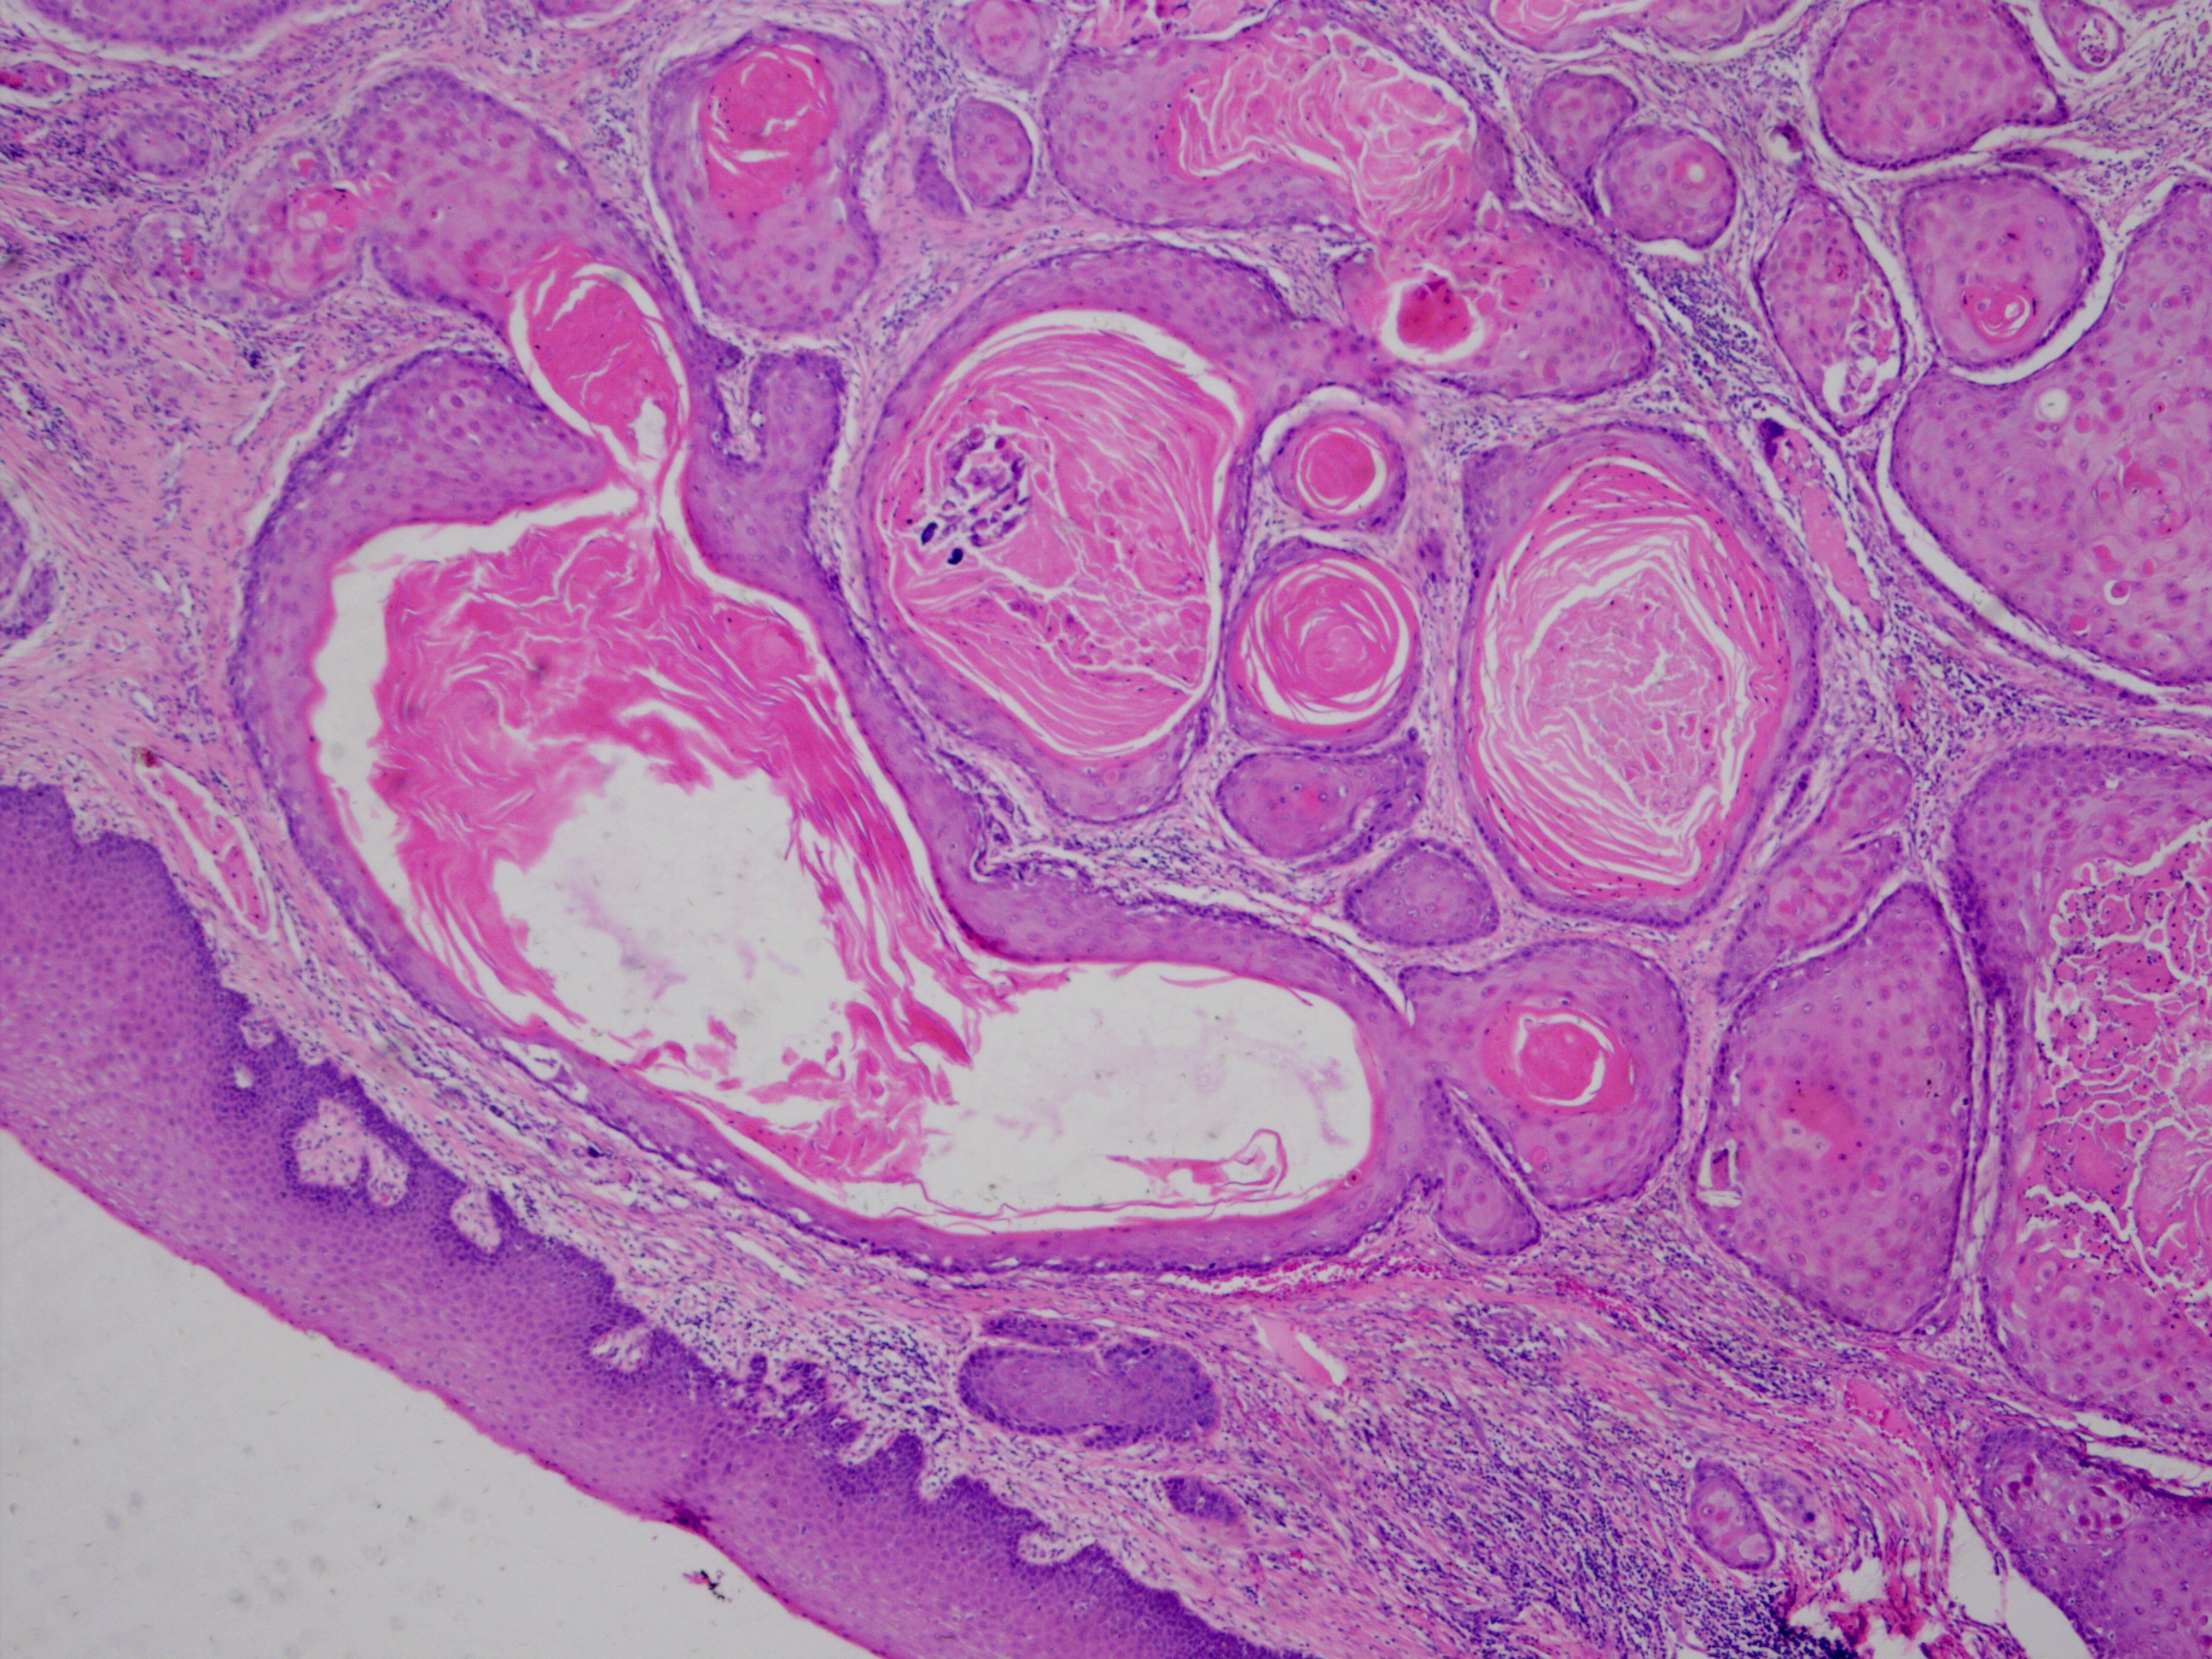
Figure 1. H&E, original magnification x40.
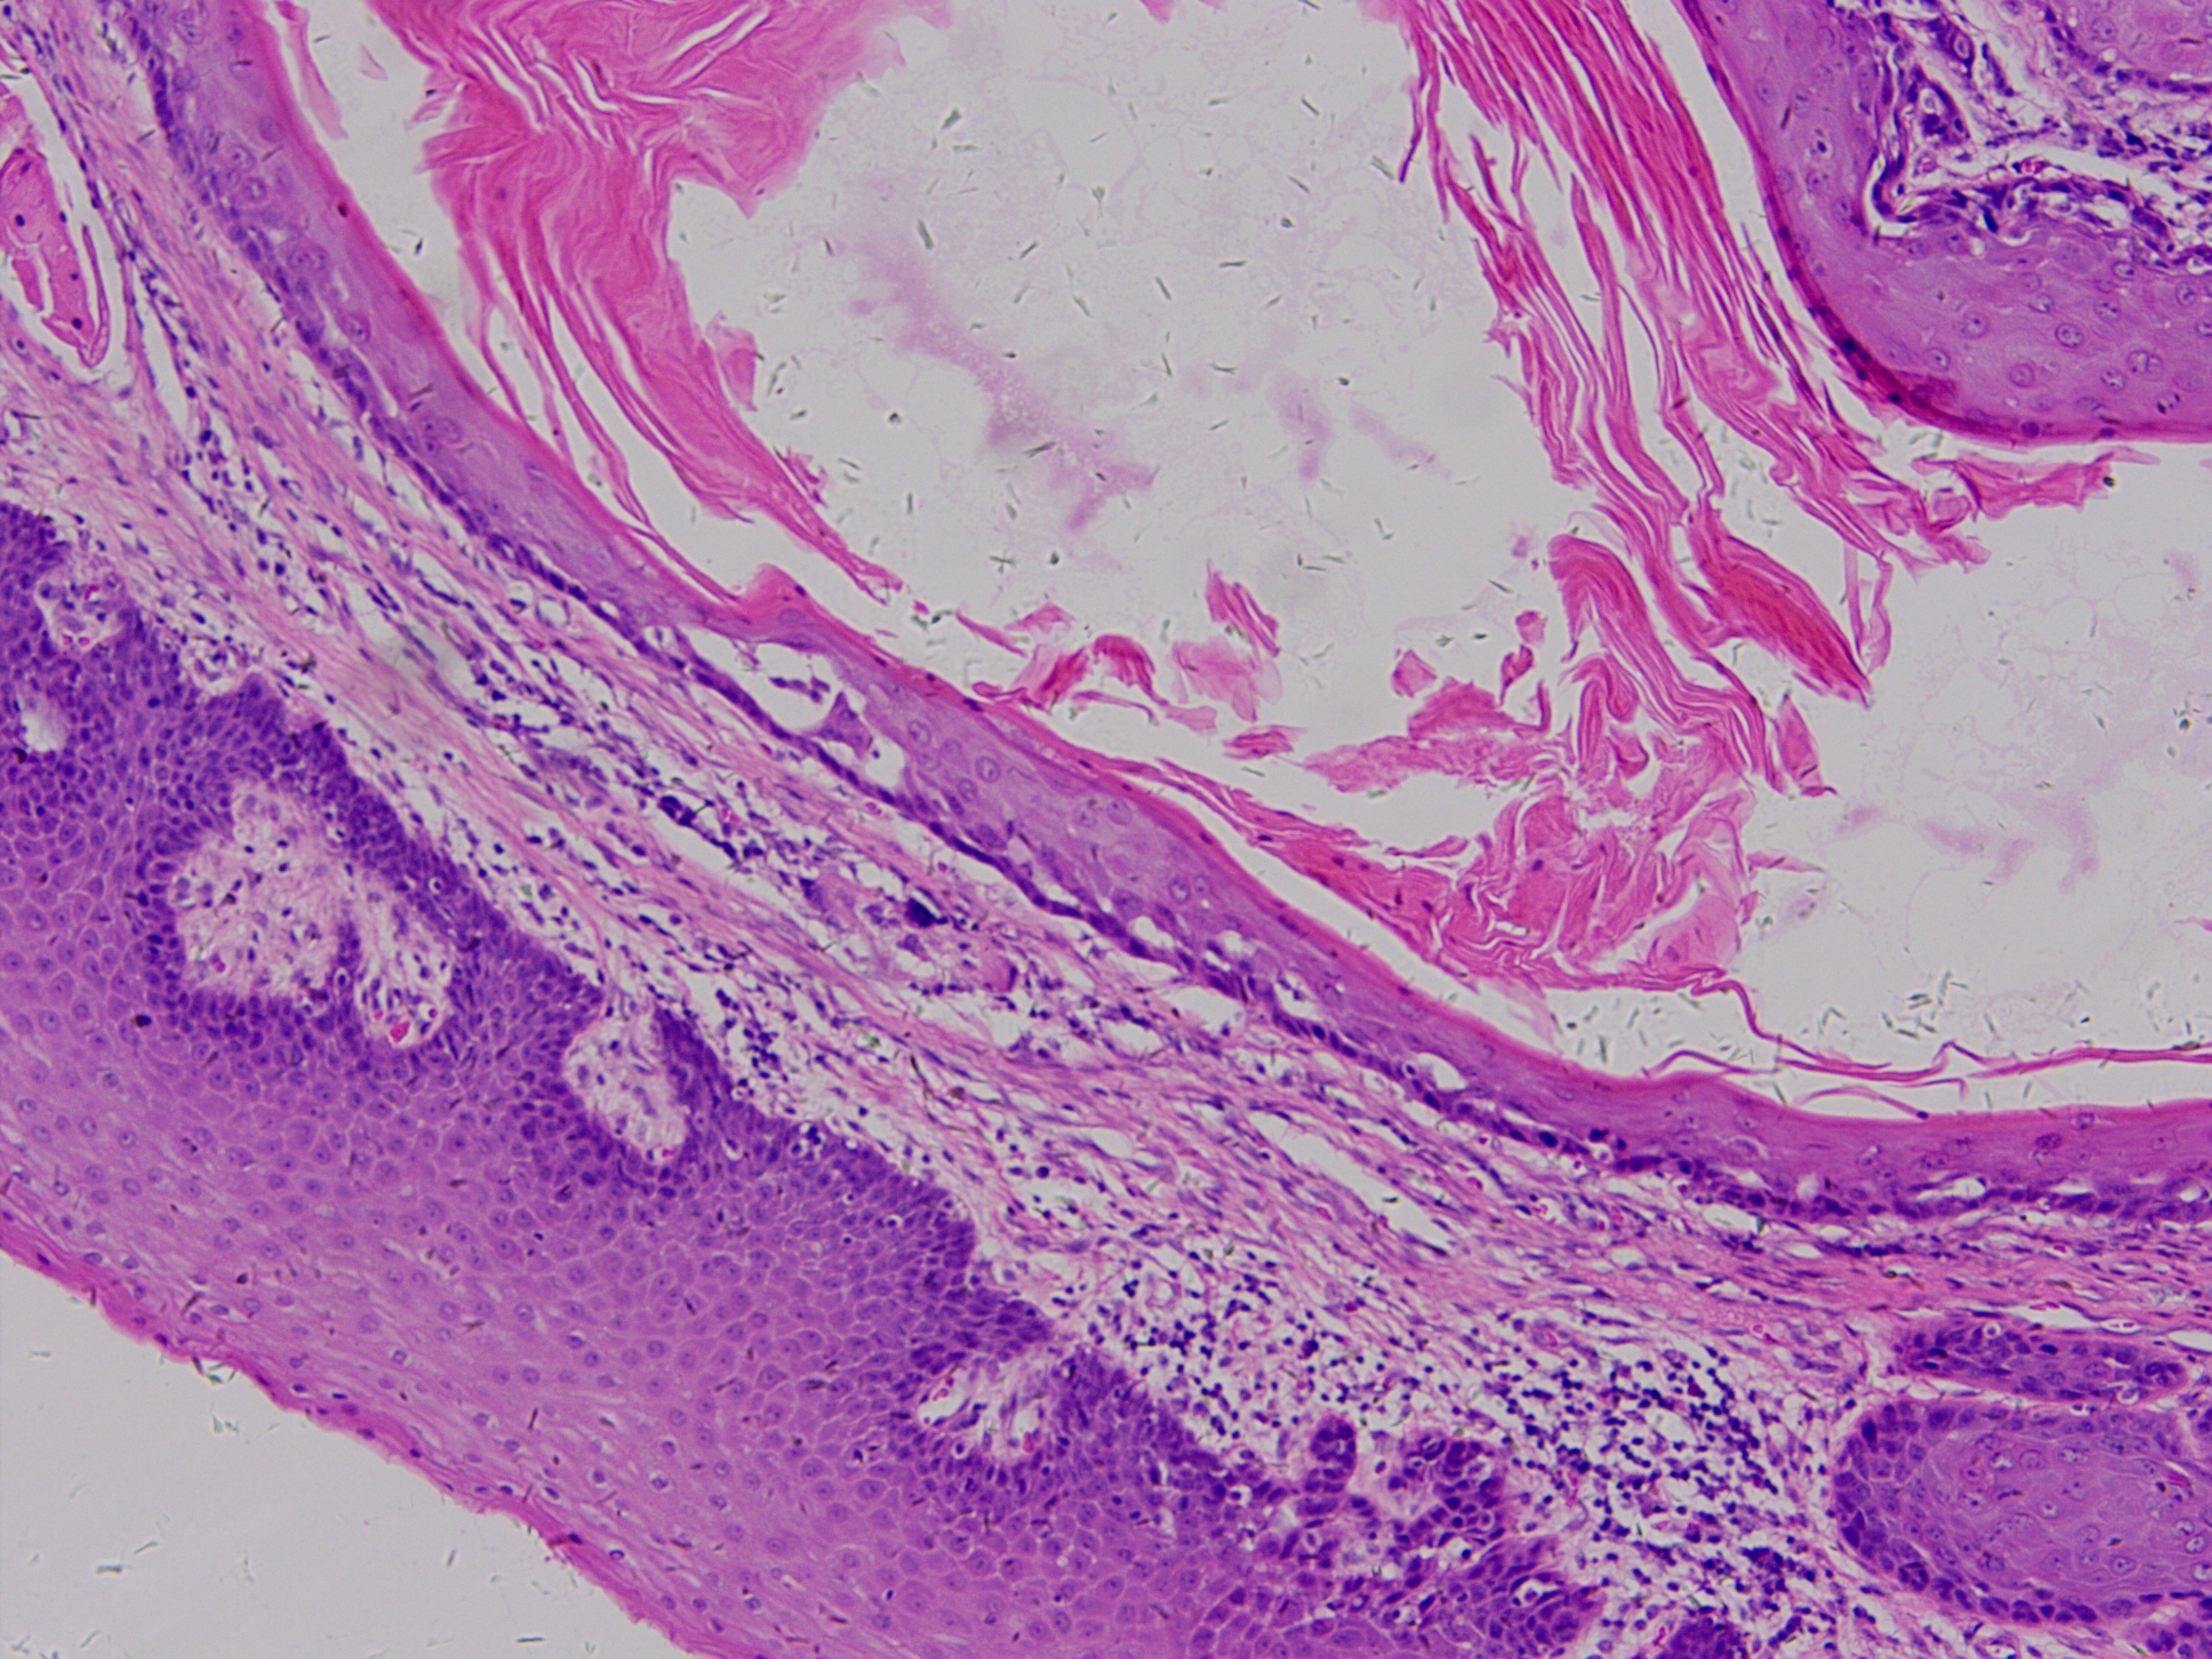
Figure 2. H&E, original magnification x100.
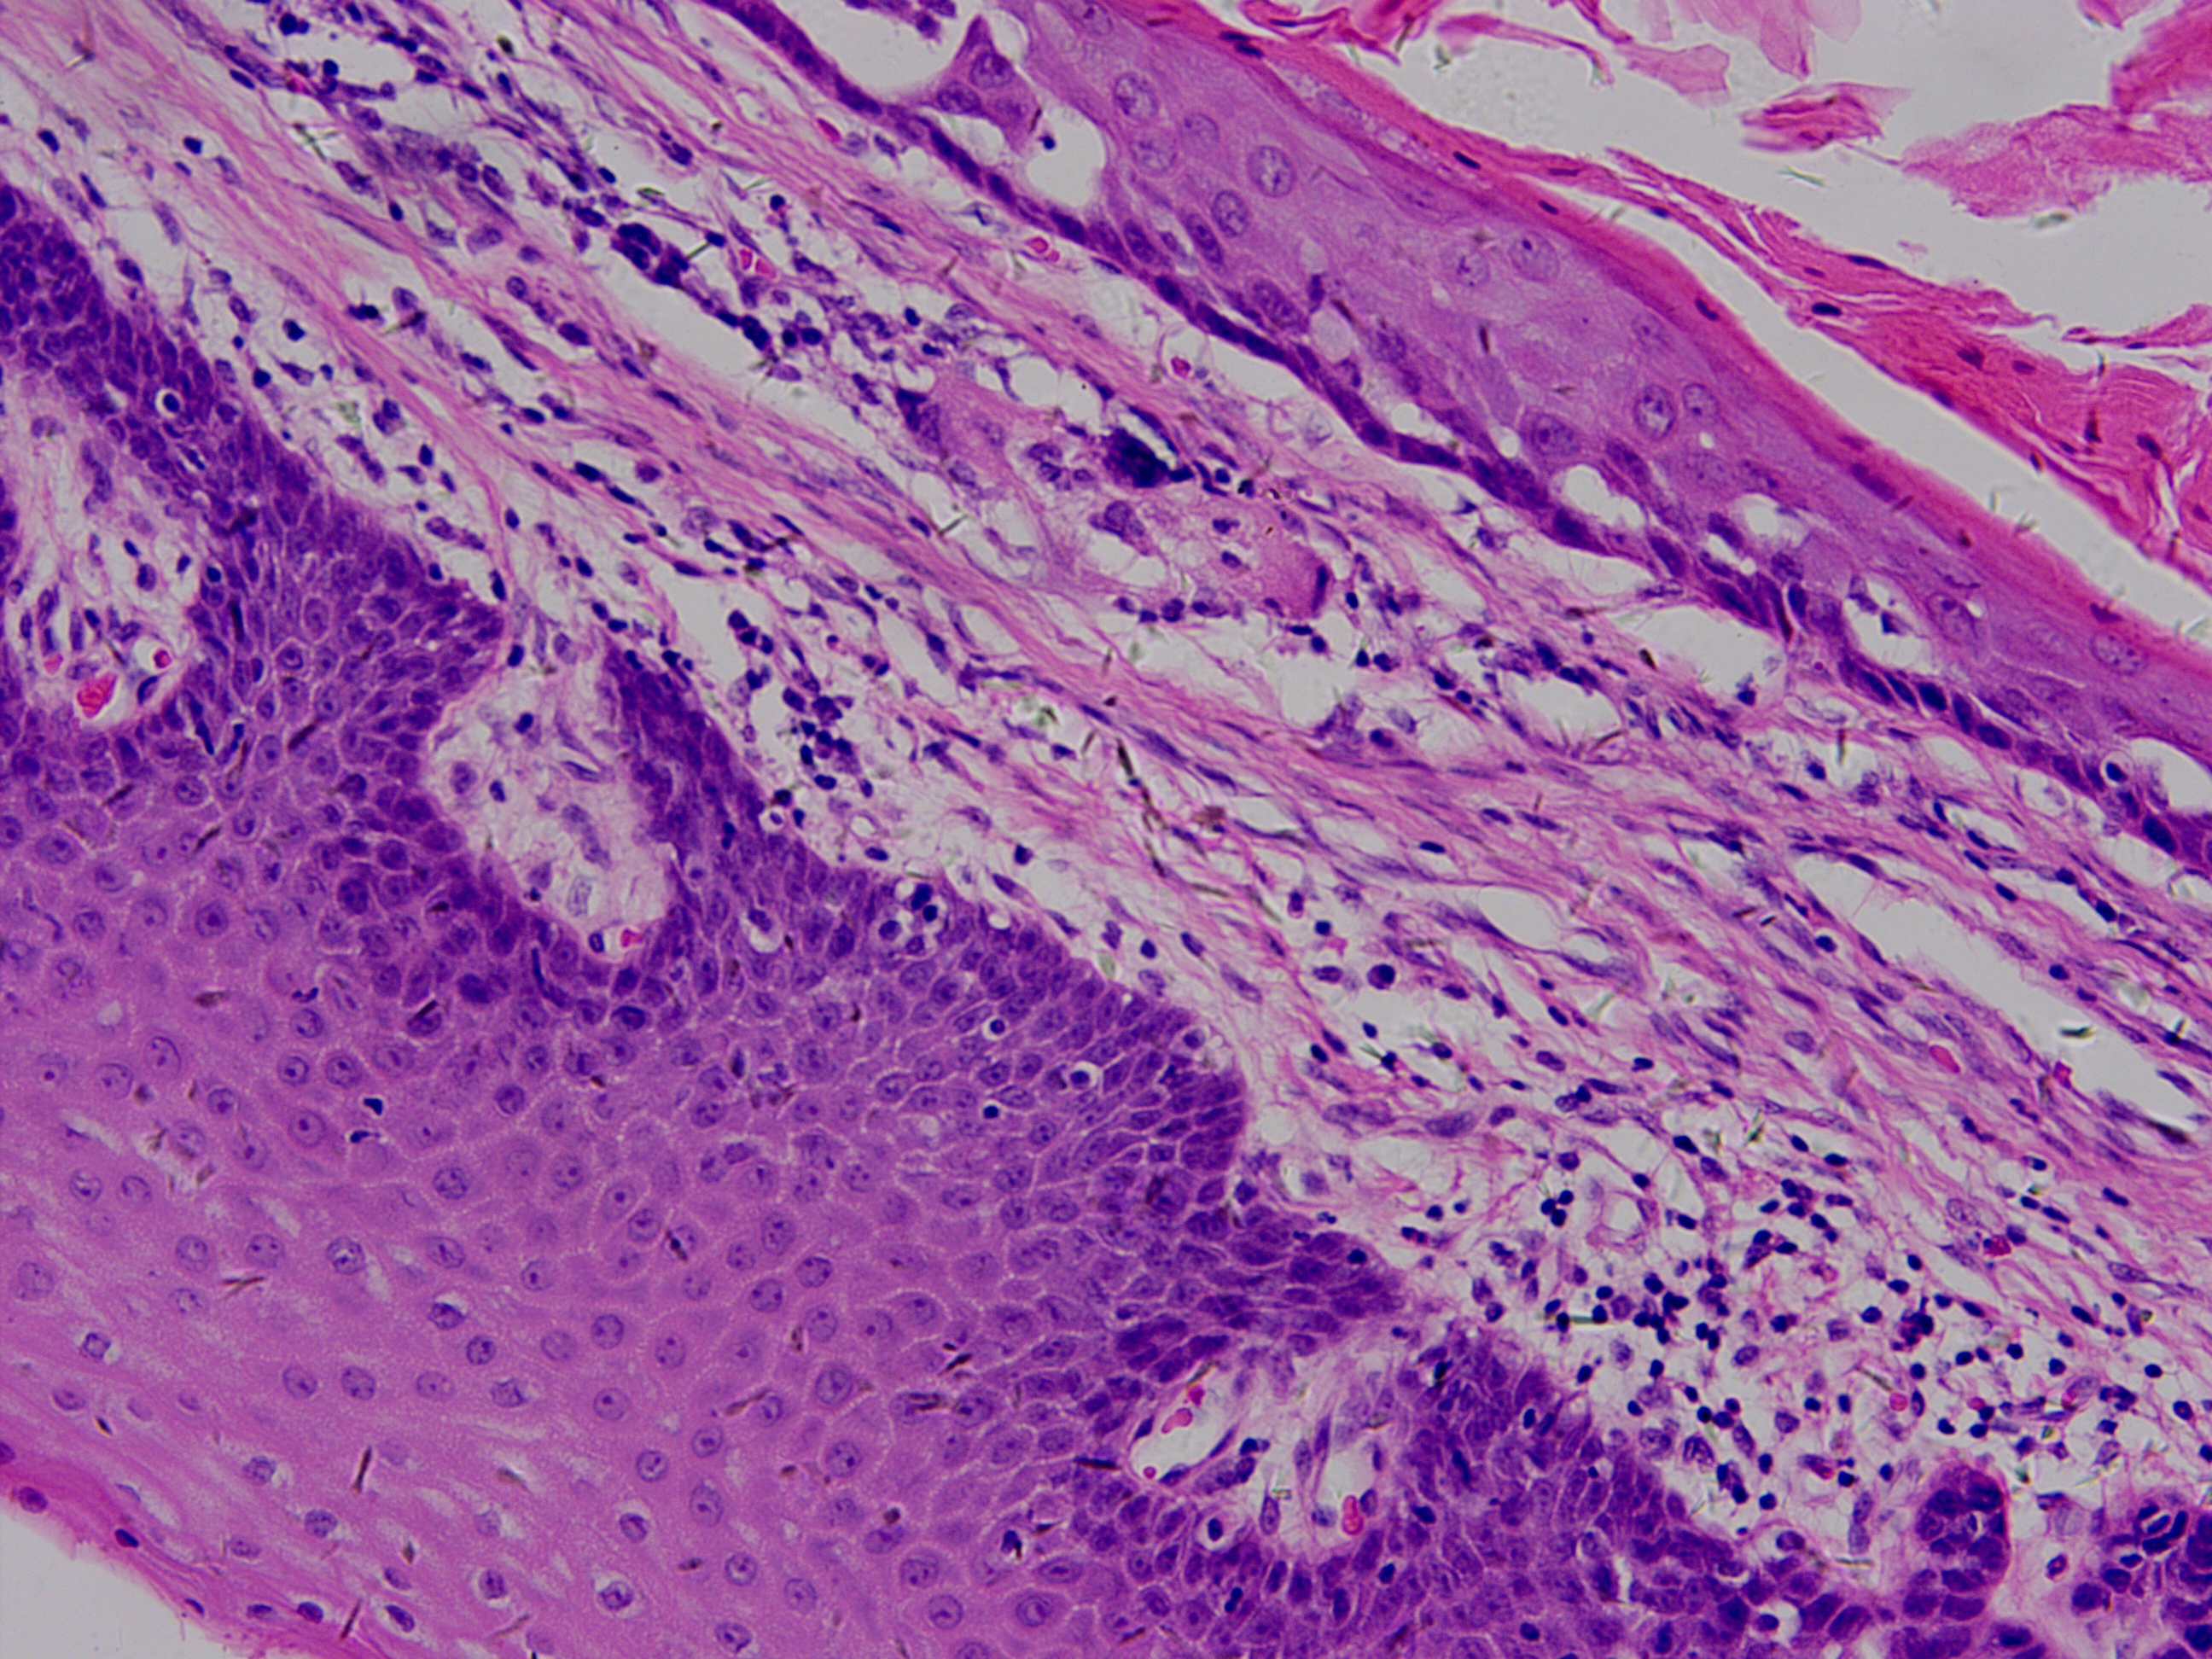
Figure 3. H&E, original magnification x200.
H&E section from the gingiva or jaw showing the lesion.
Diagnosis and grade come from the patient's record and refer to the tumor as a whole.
The tumor was diagnosed as oral squamous cell carcinoma, well differentiated.